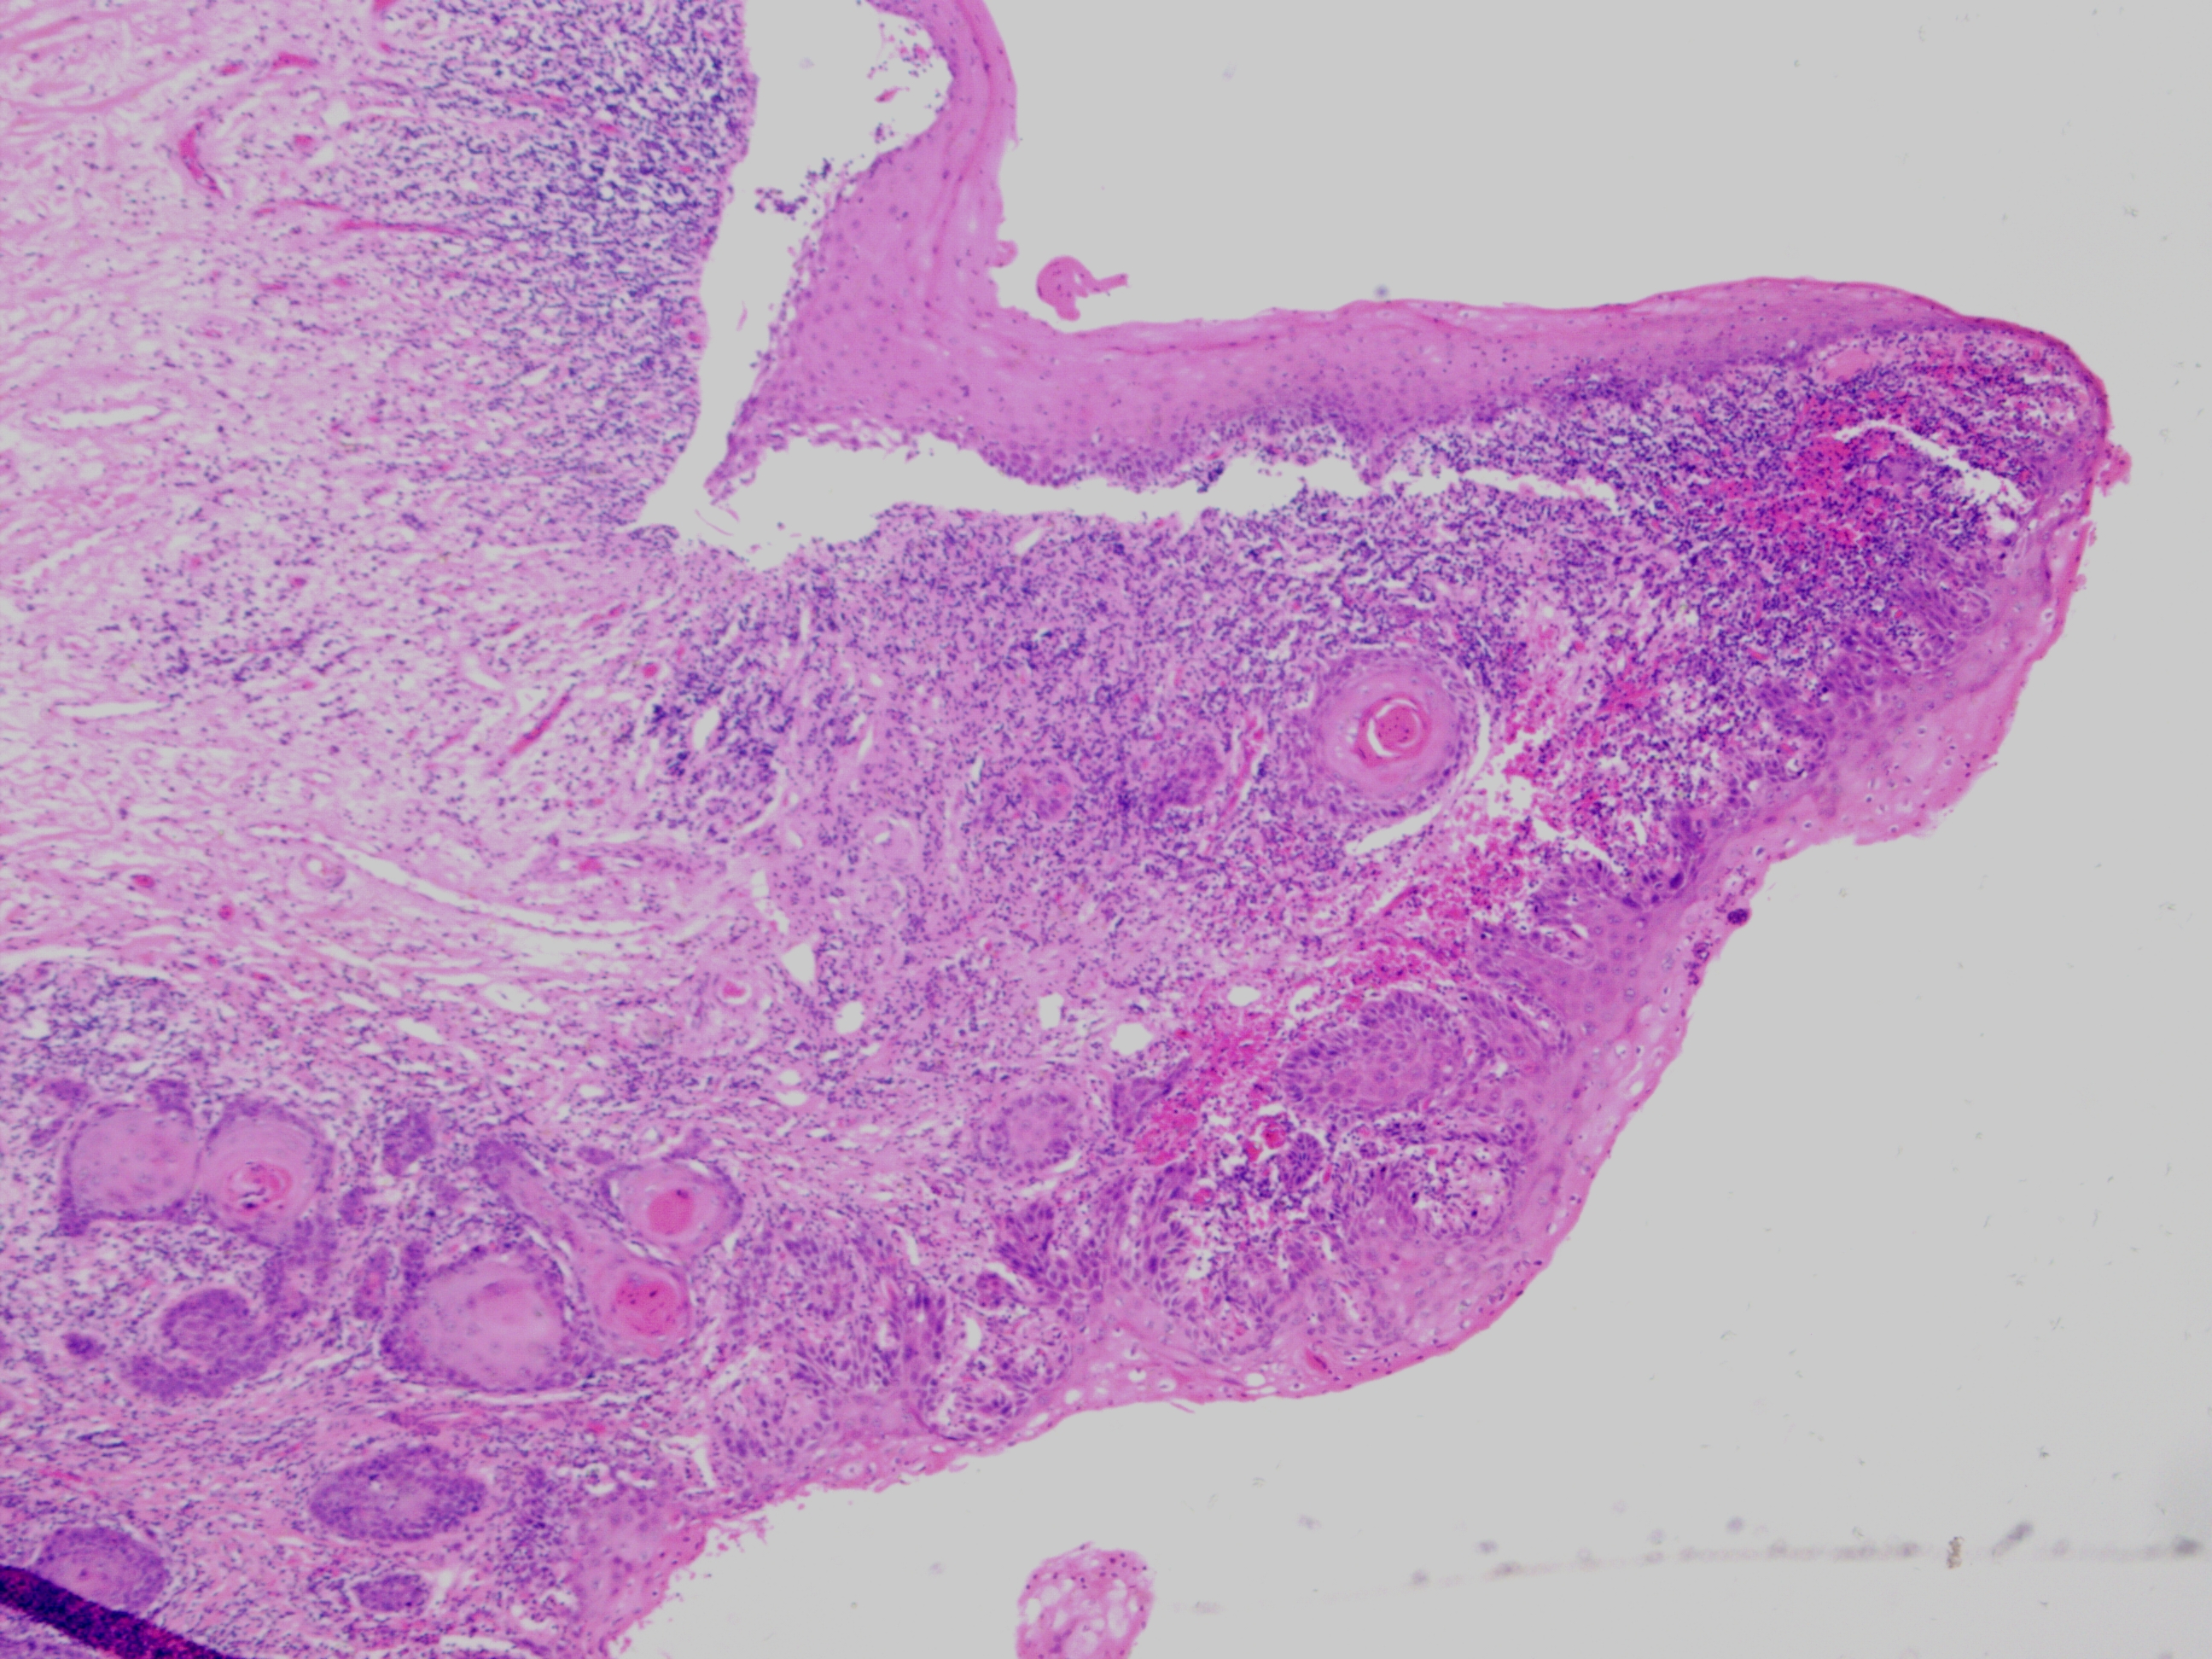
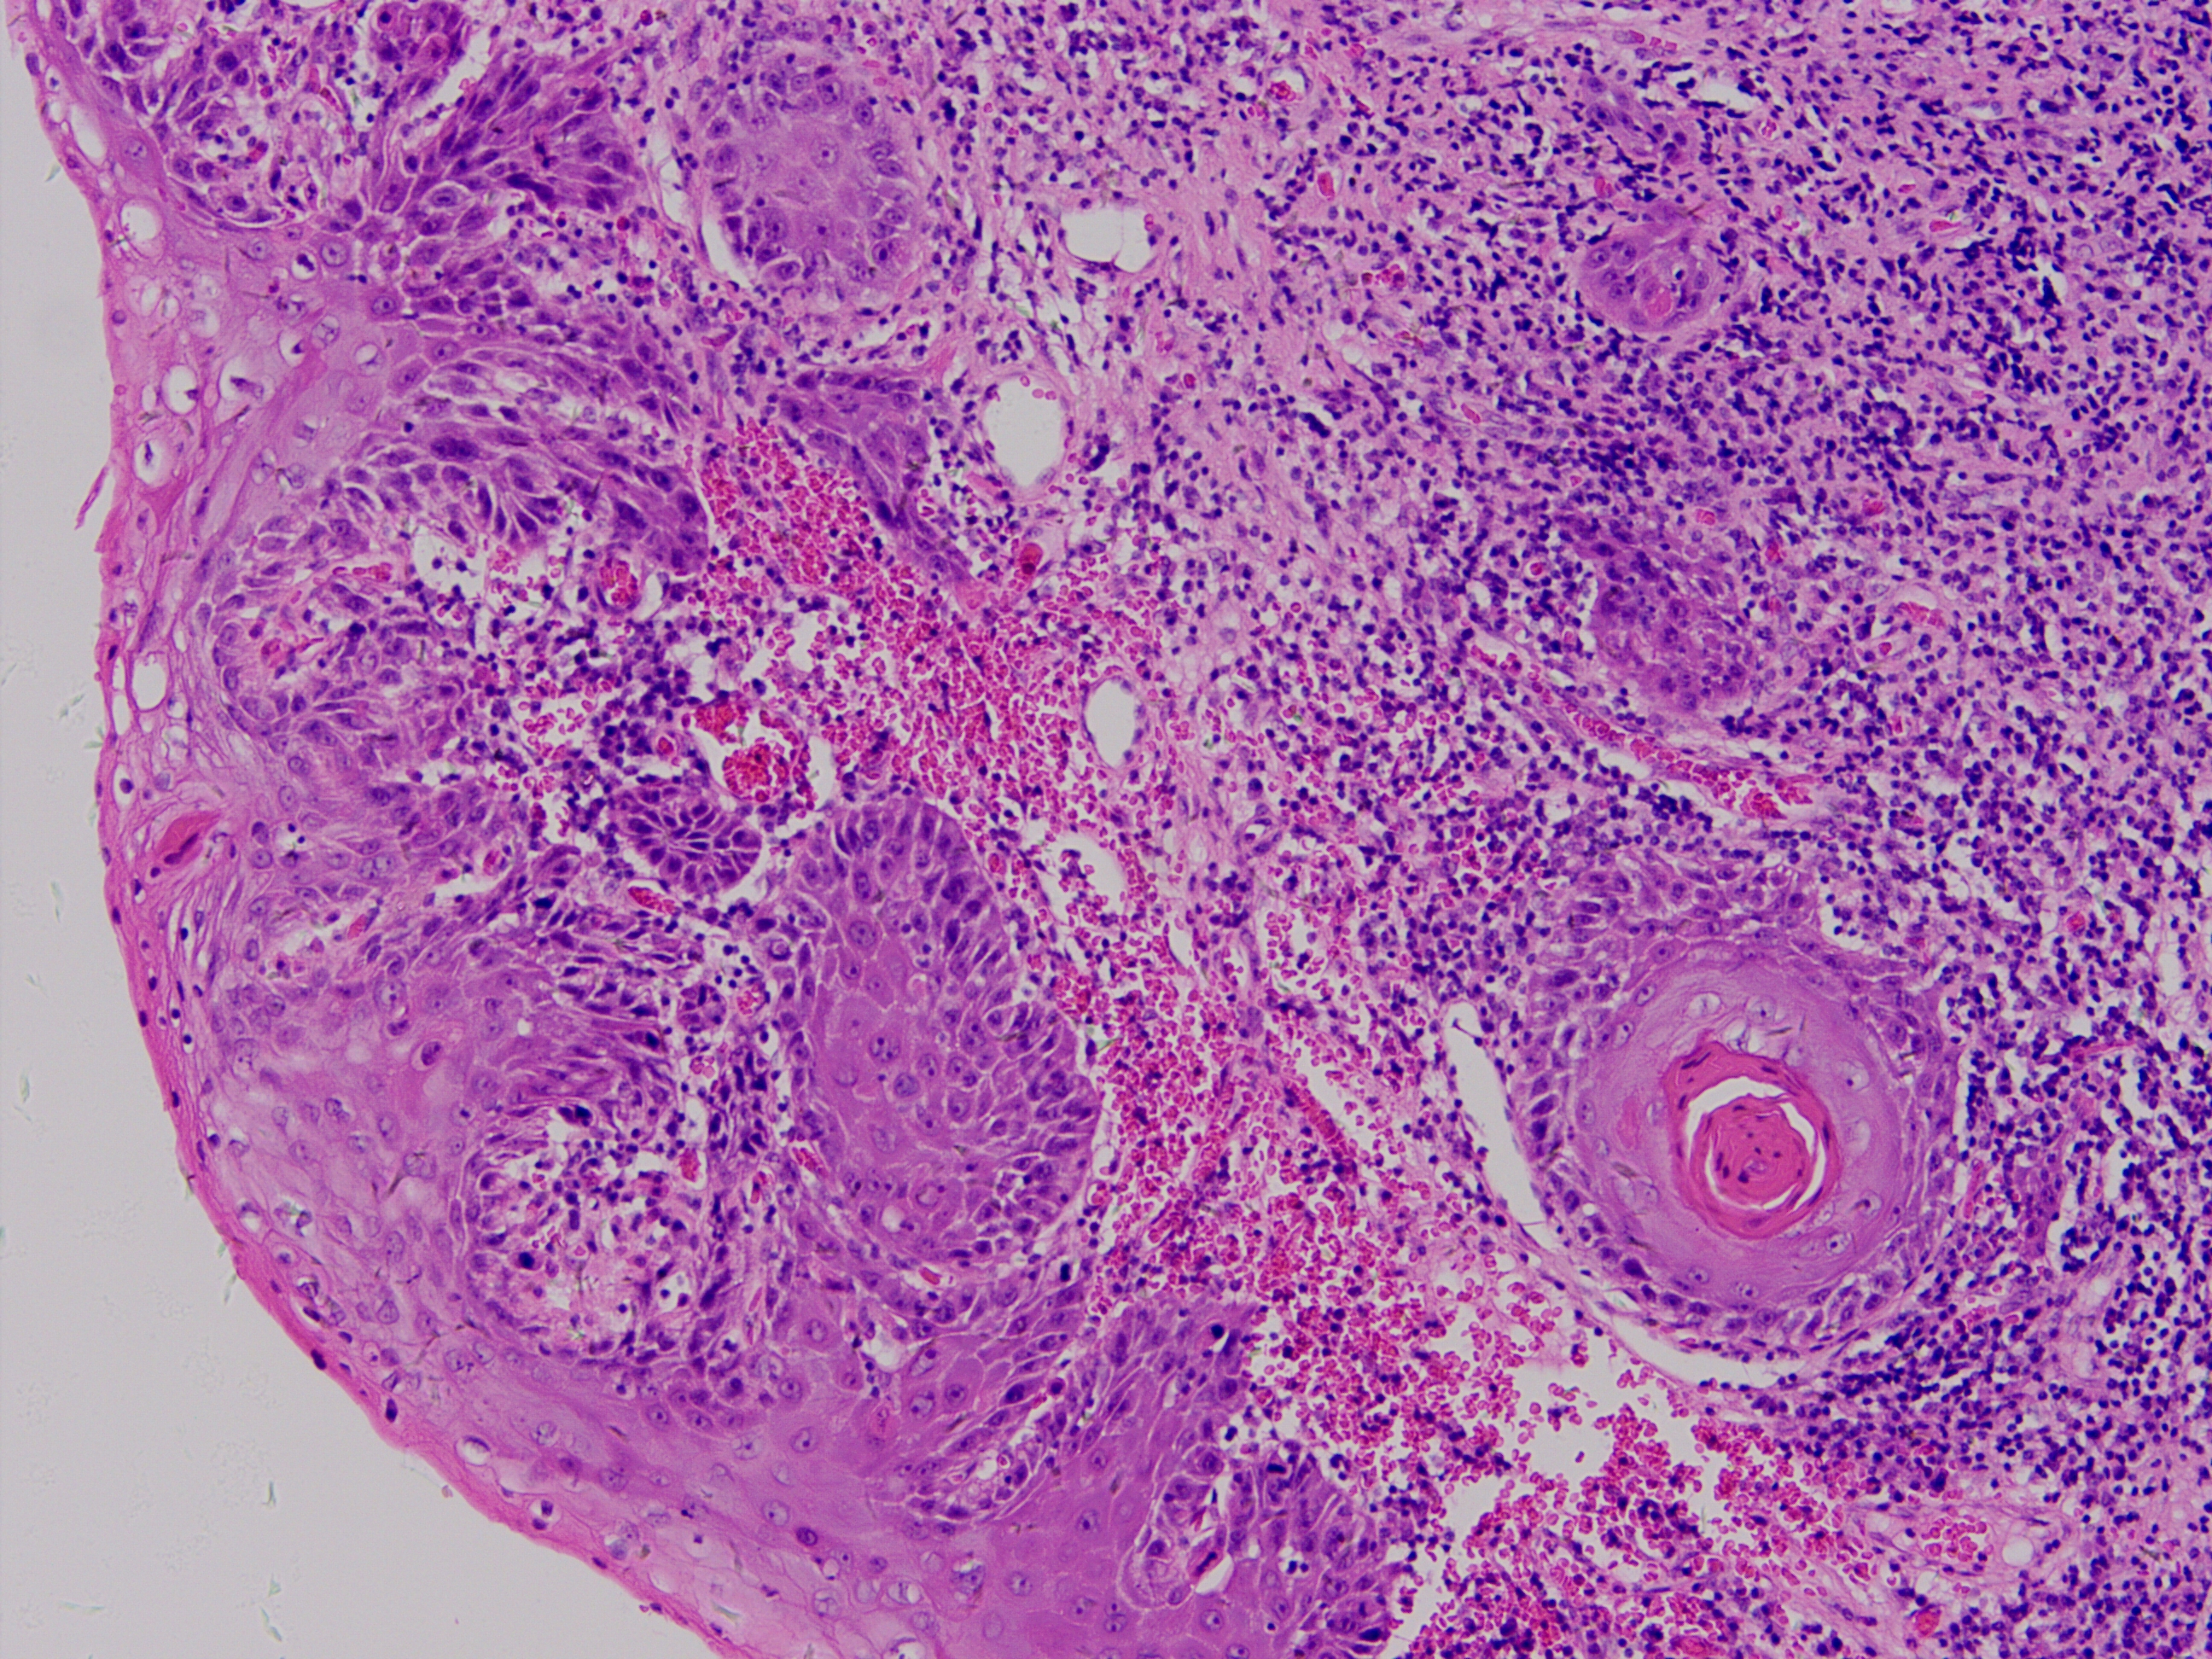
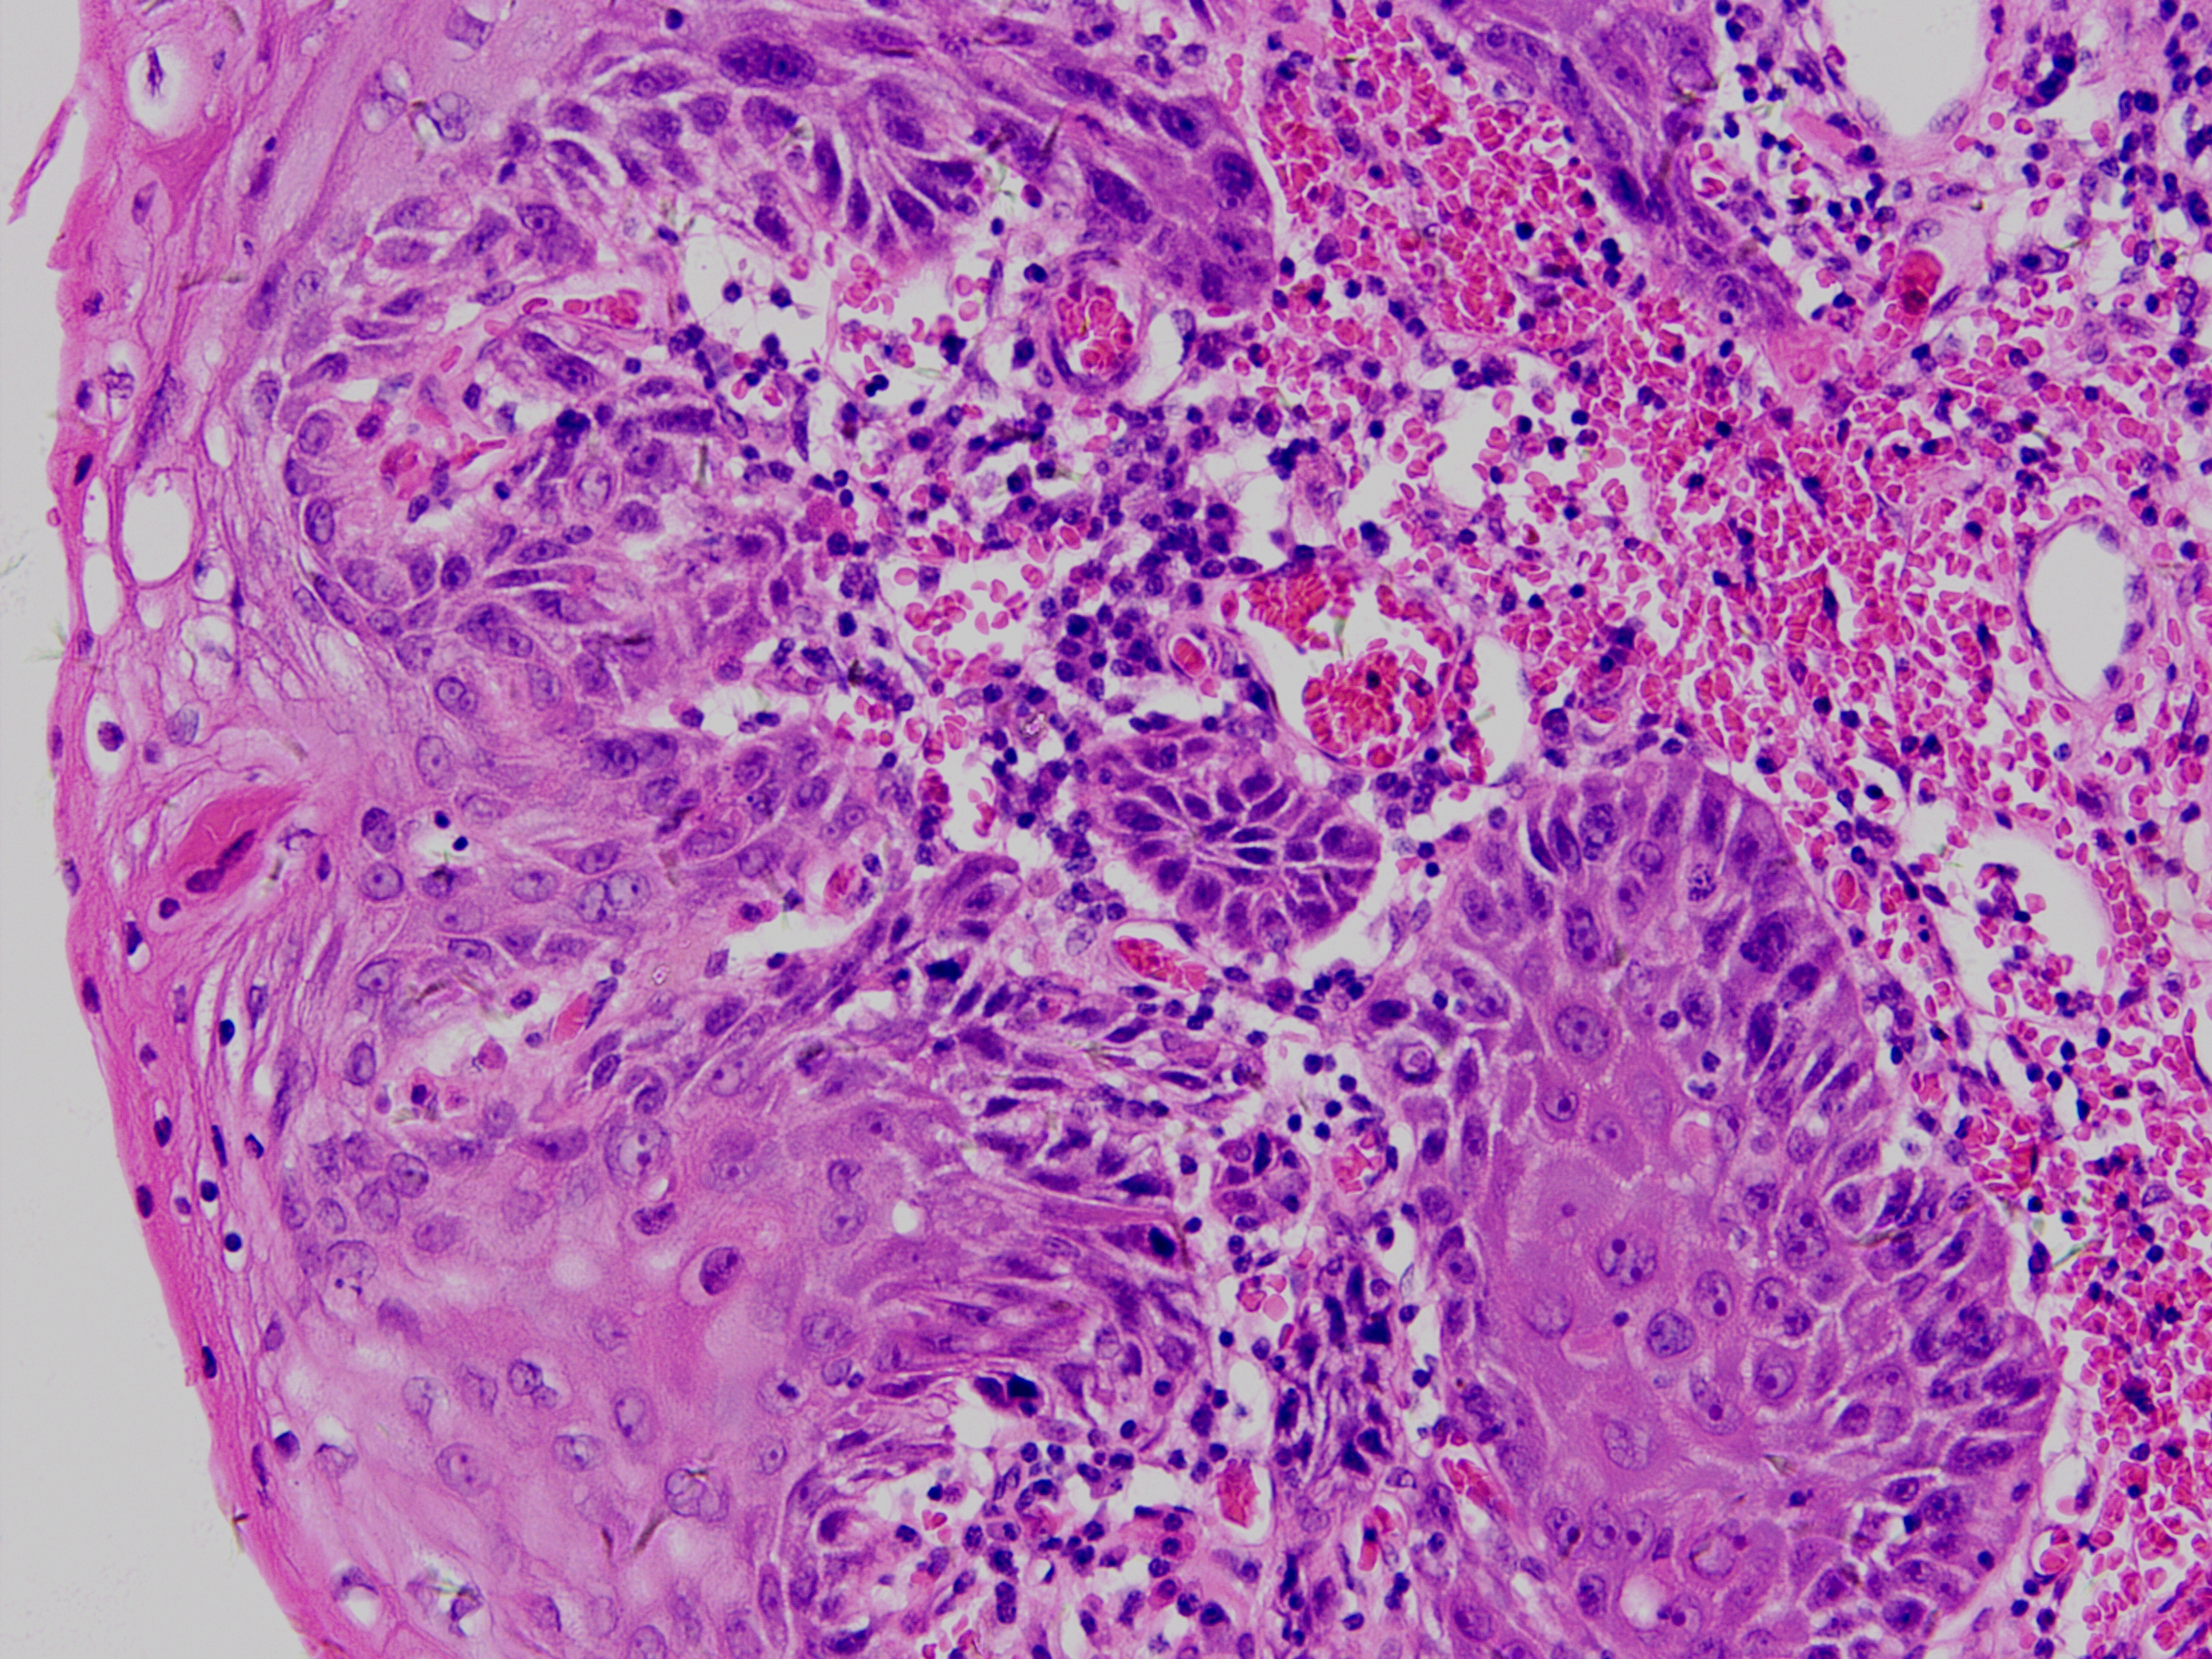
Hematoxylin and eosin section from the gingiva or jaw, with the tumor photographed through the microscope with objectives of 4×, 10× and 20×, in that order.
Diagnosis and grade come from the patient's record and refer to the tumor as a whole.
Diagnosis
Squamous cell carcinoma (SCC), moderately differentiated.